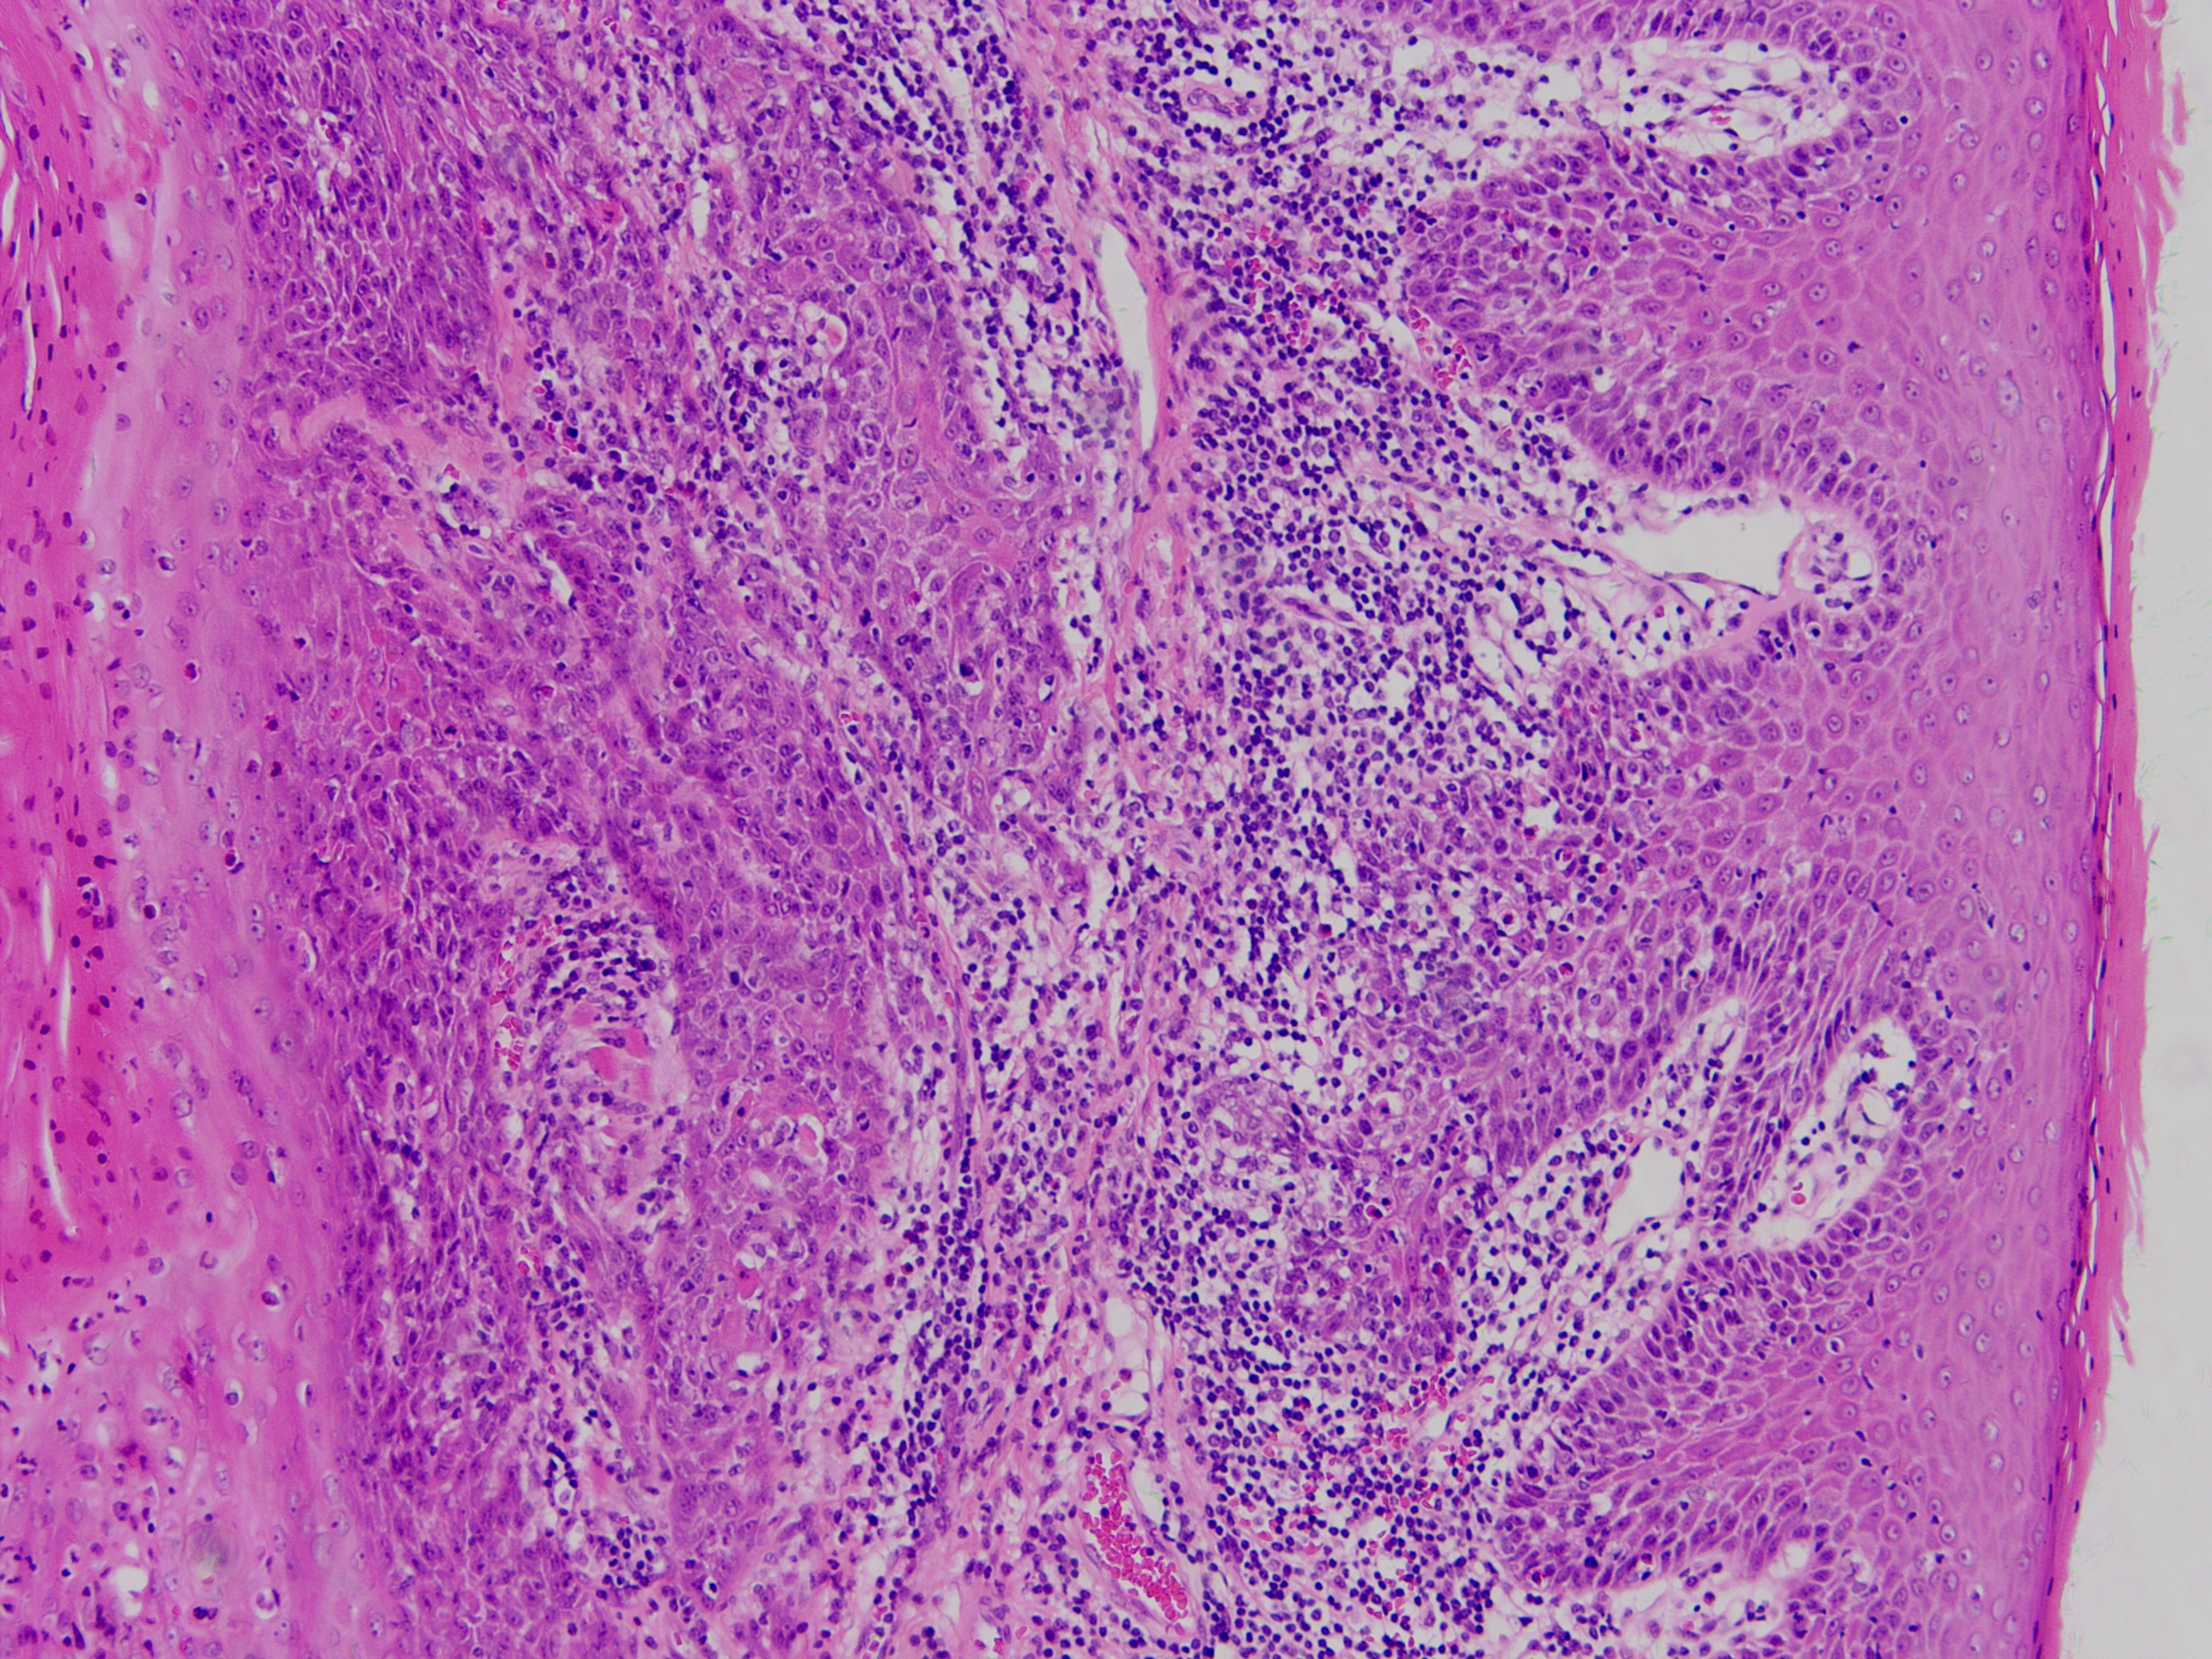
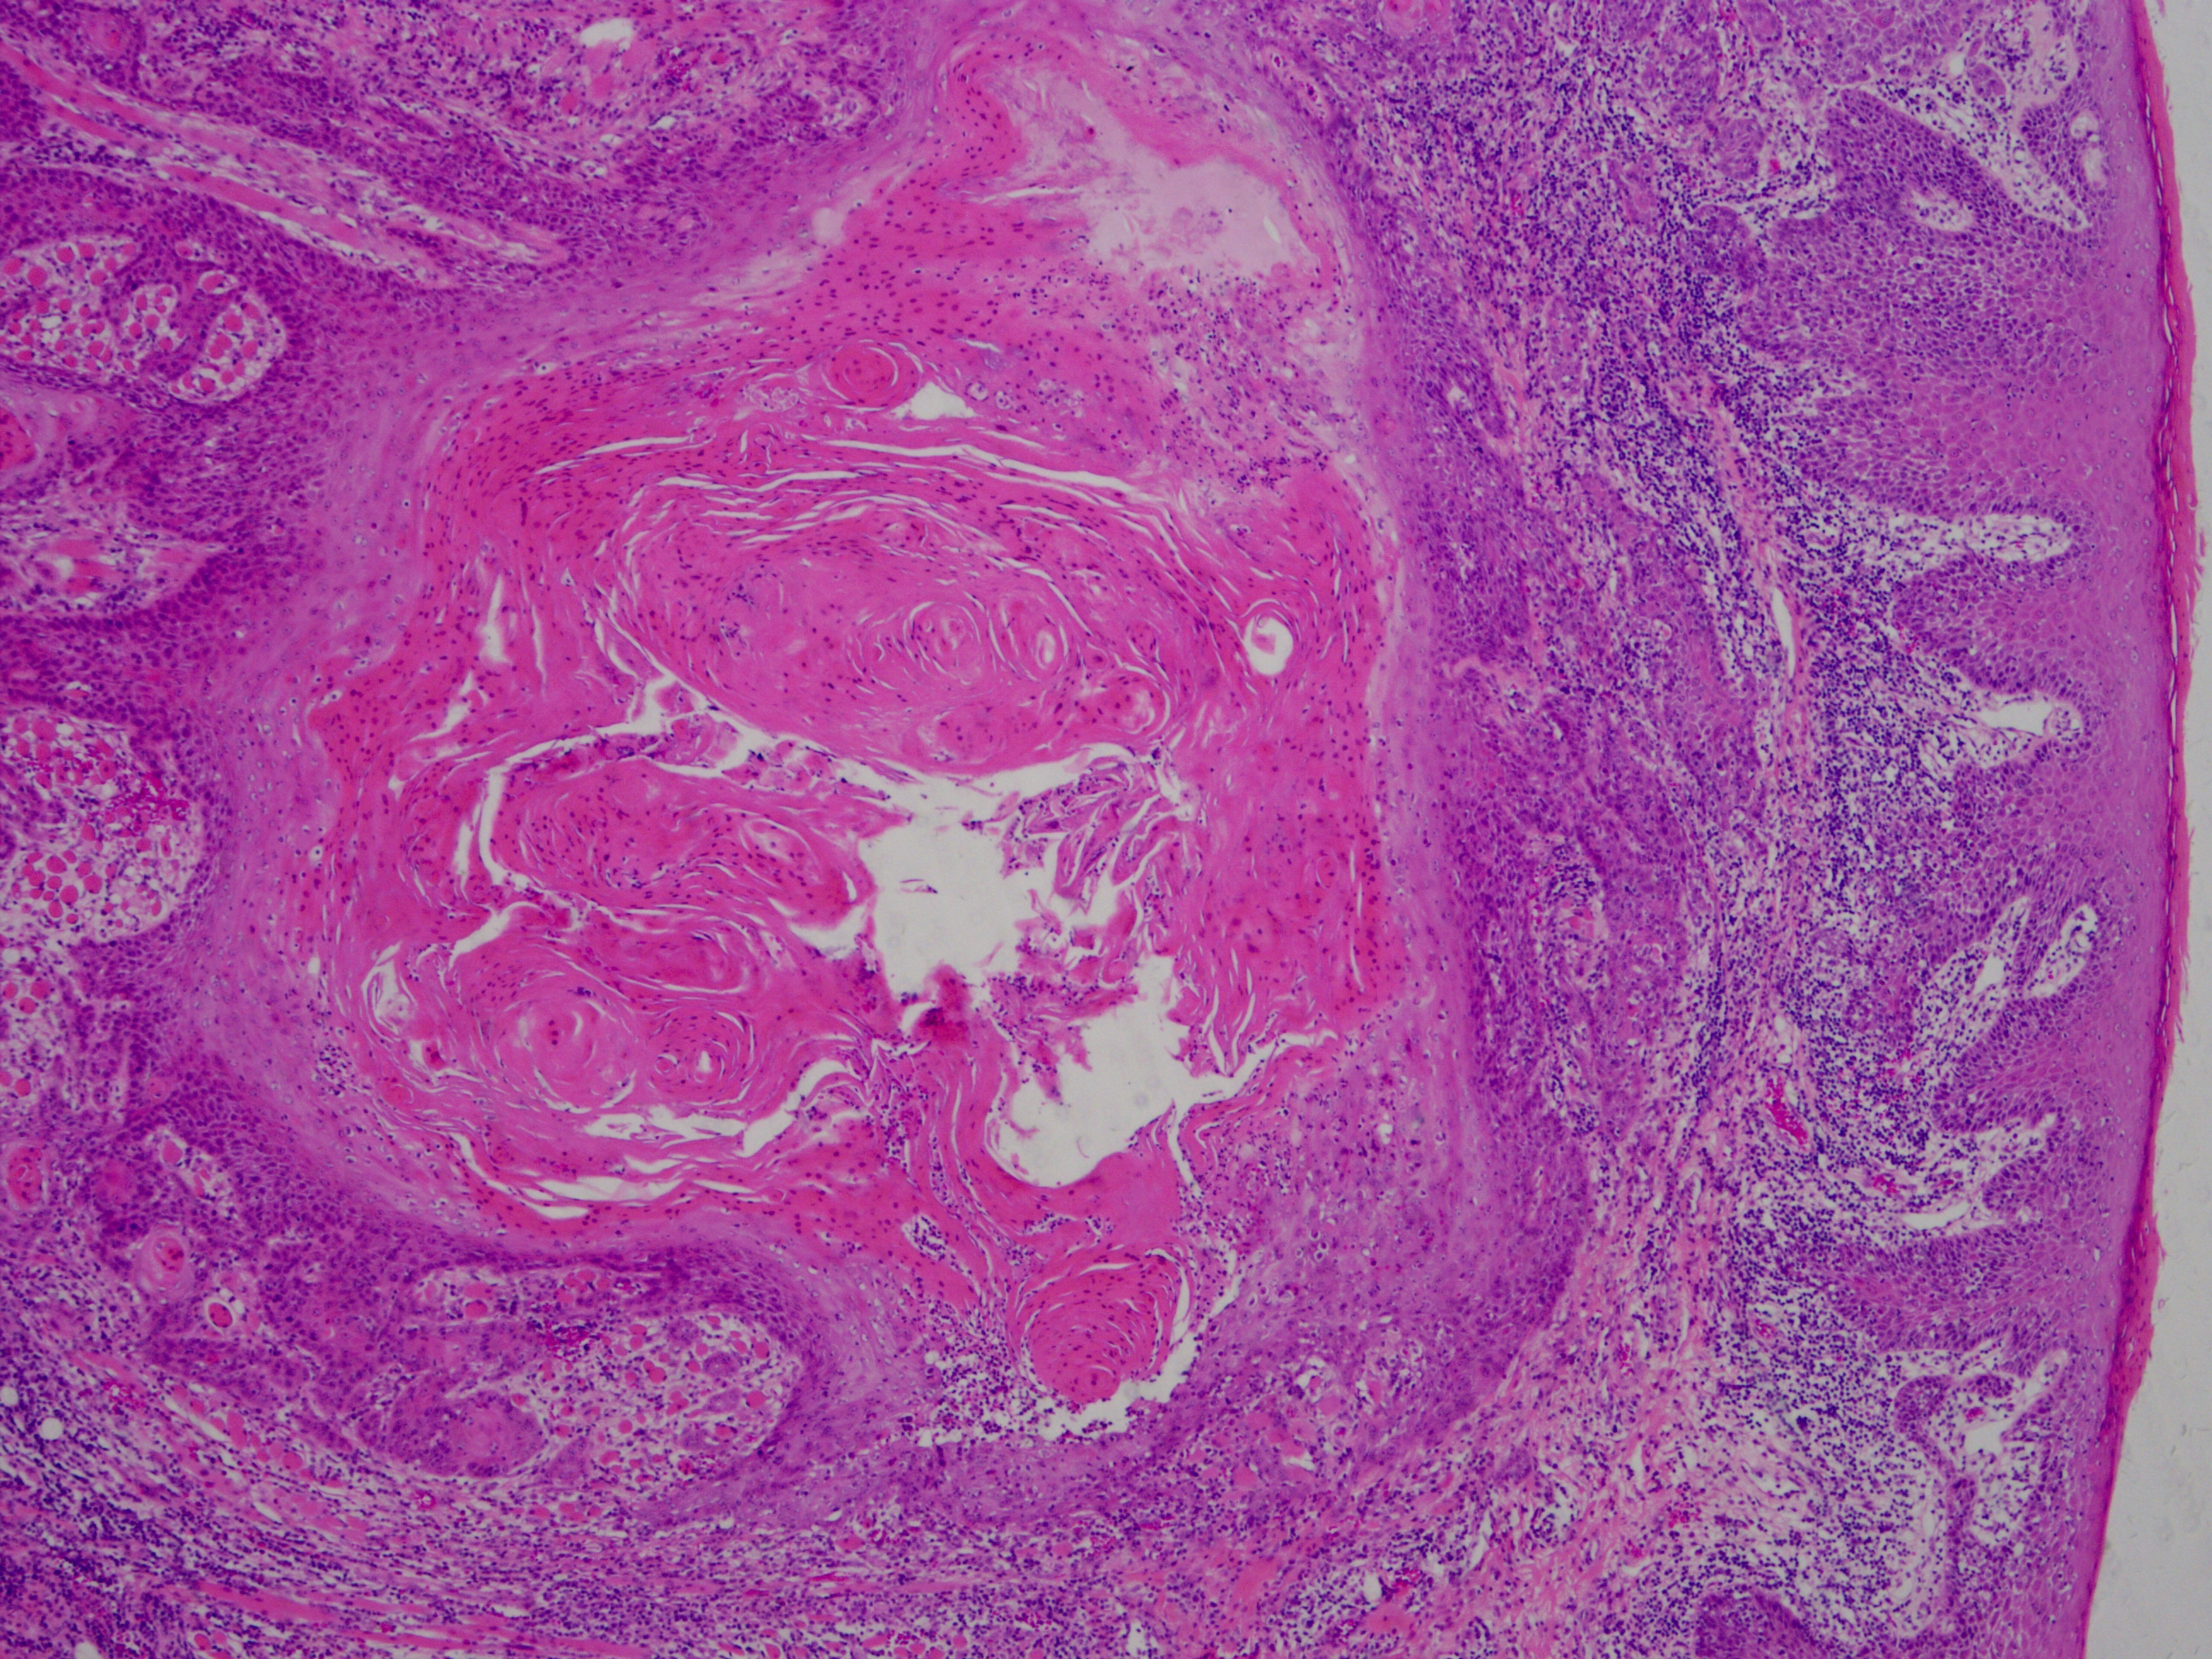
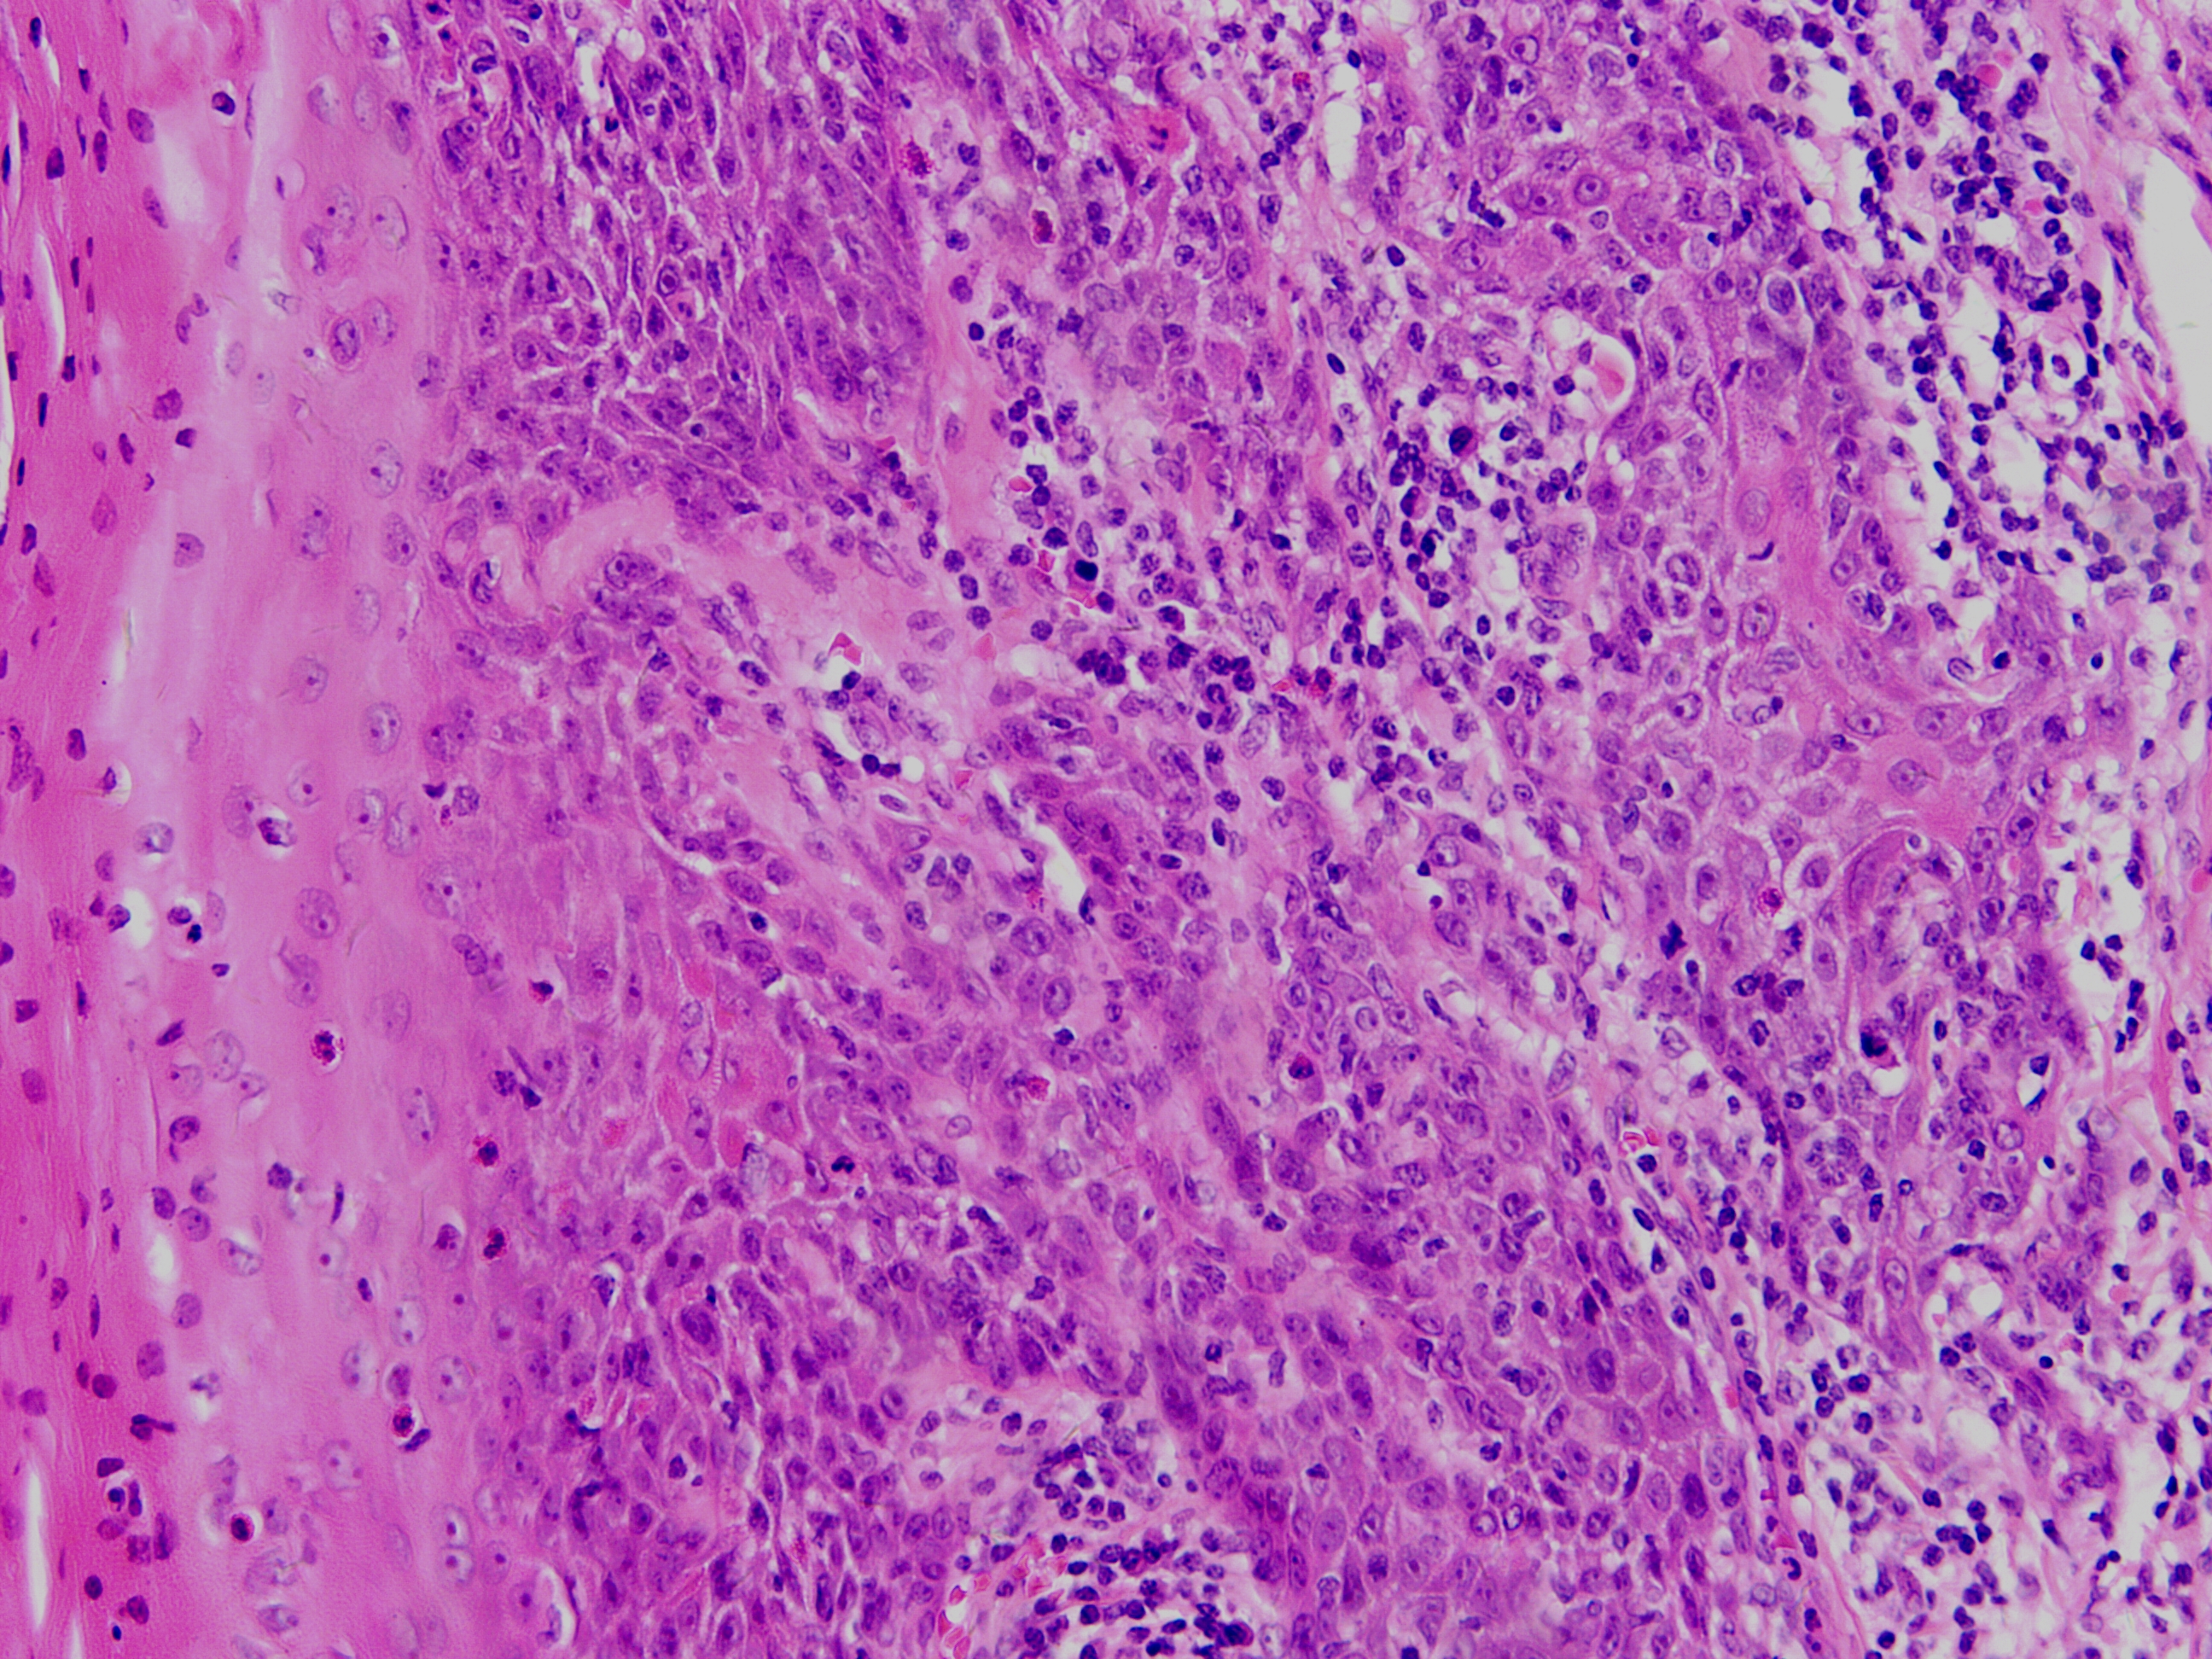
H&E section from the tongue showing the lesion using 10x, 4x and 20x objectives, in that order.
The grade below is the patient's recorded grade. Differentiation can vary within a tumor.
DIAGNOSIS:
Moderately differentiated oral squamous cell carcinoma.